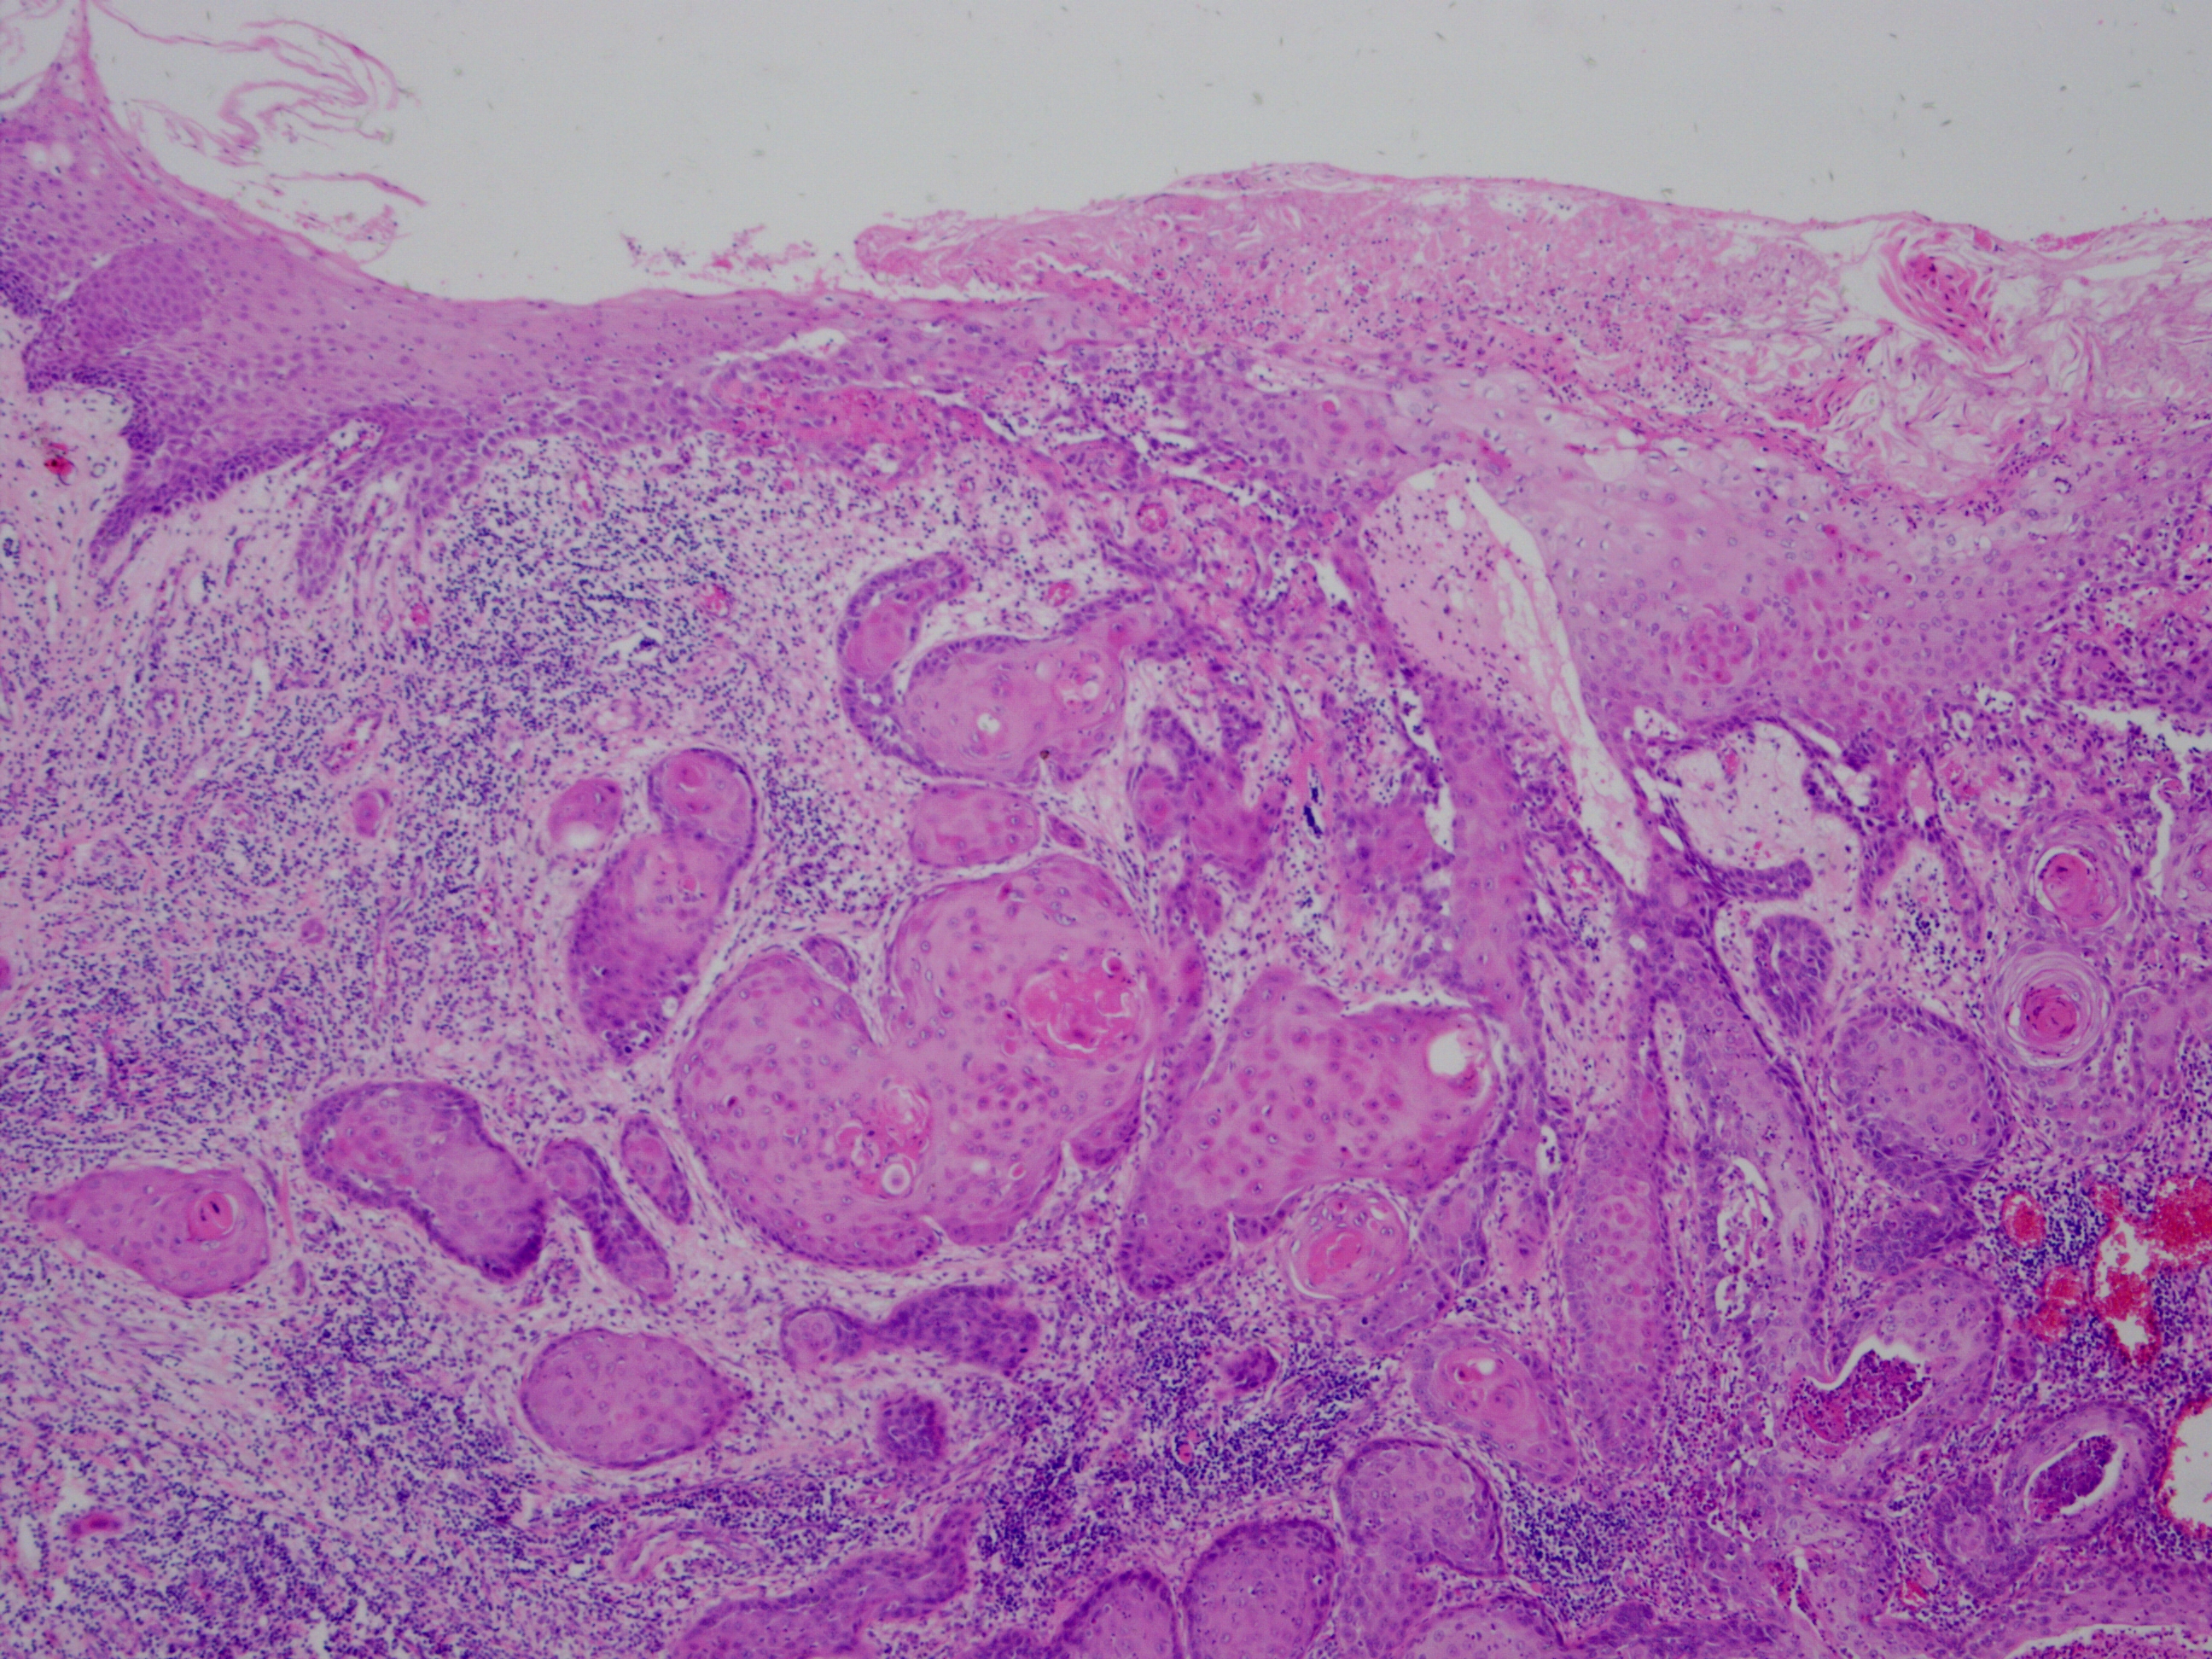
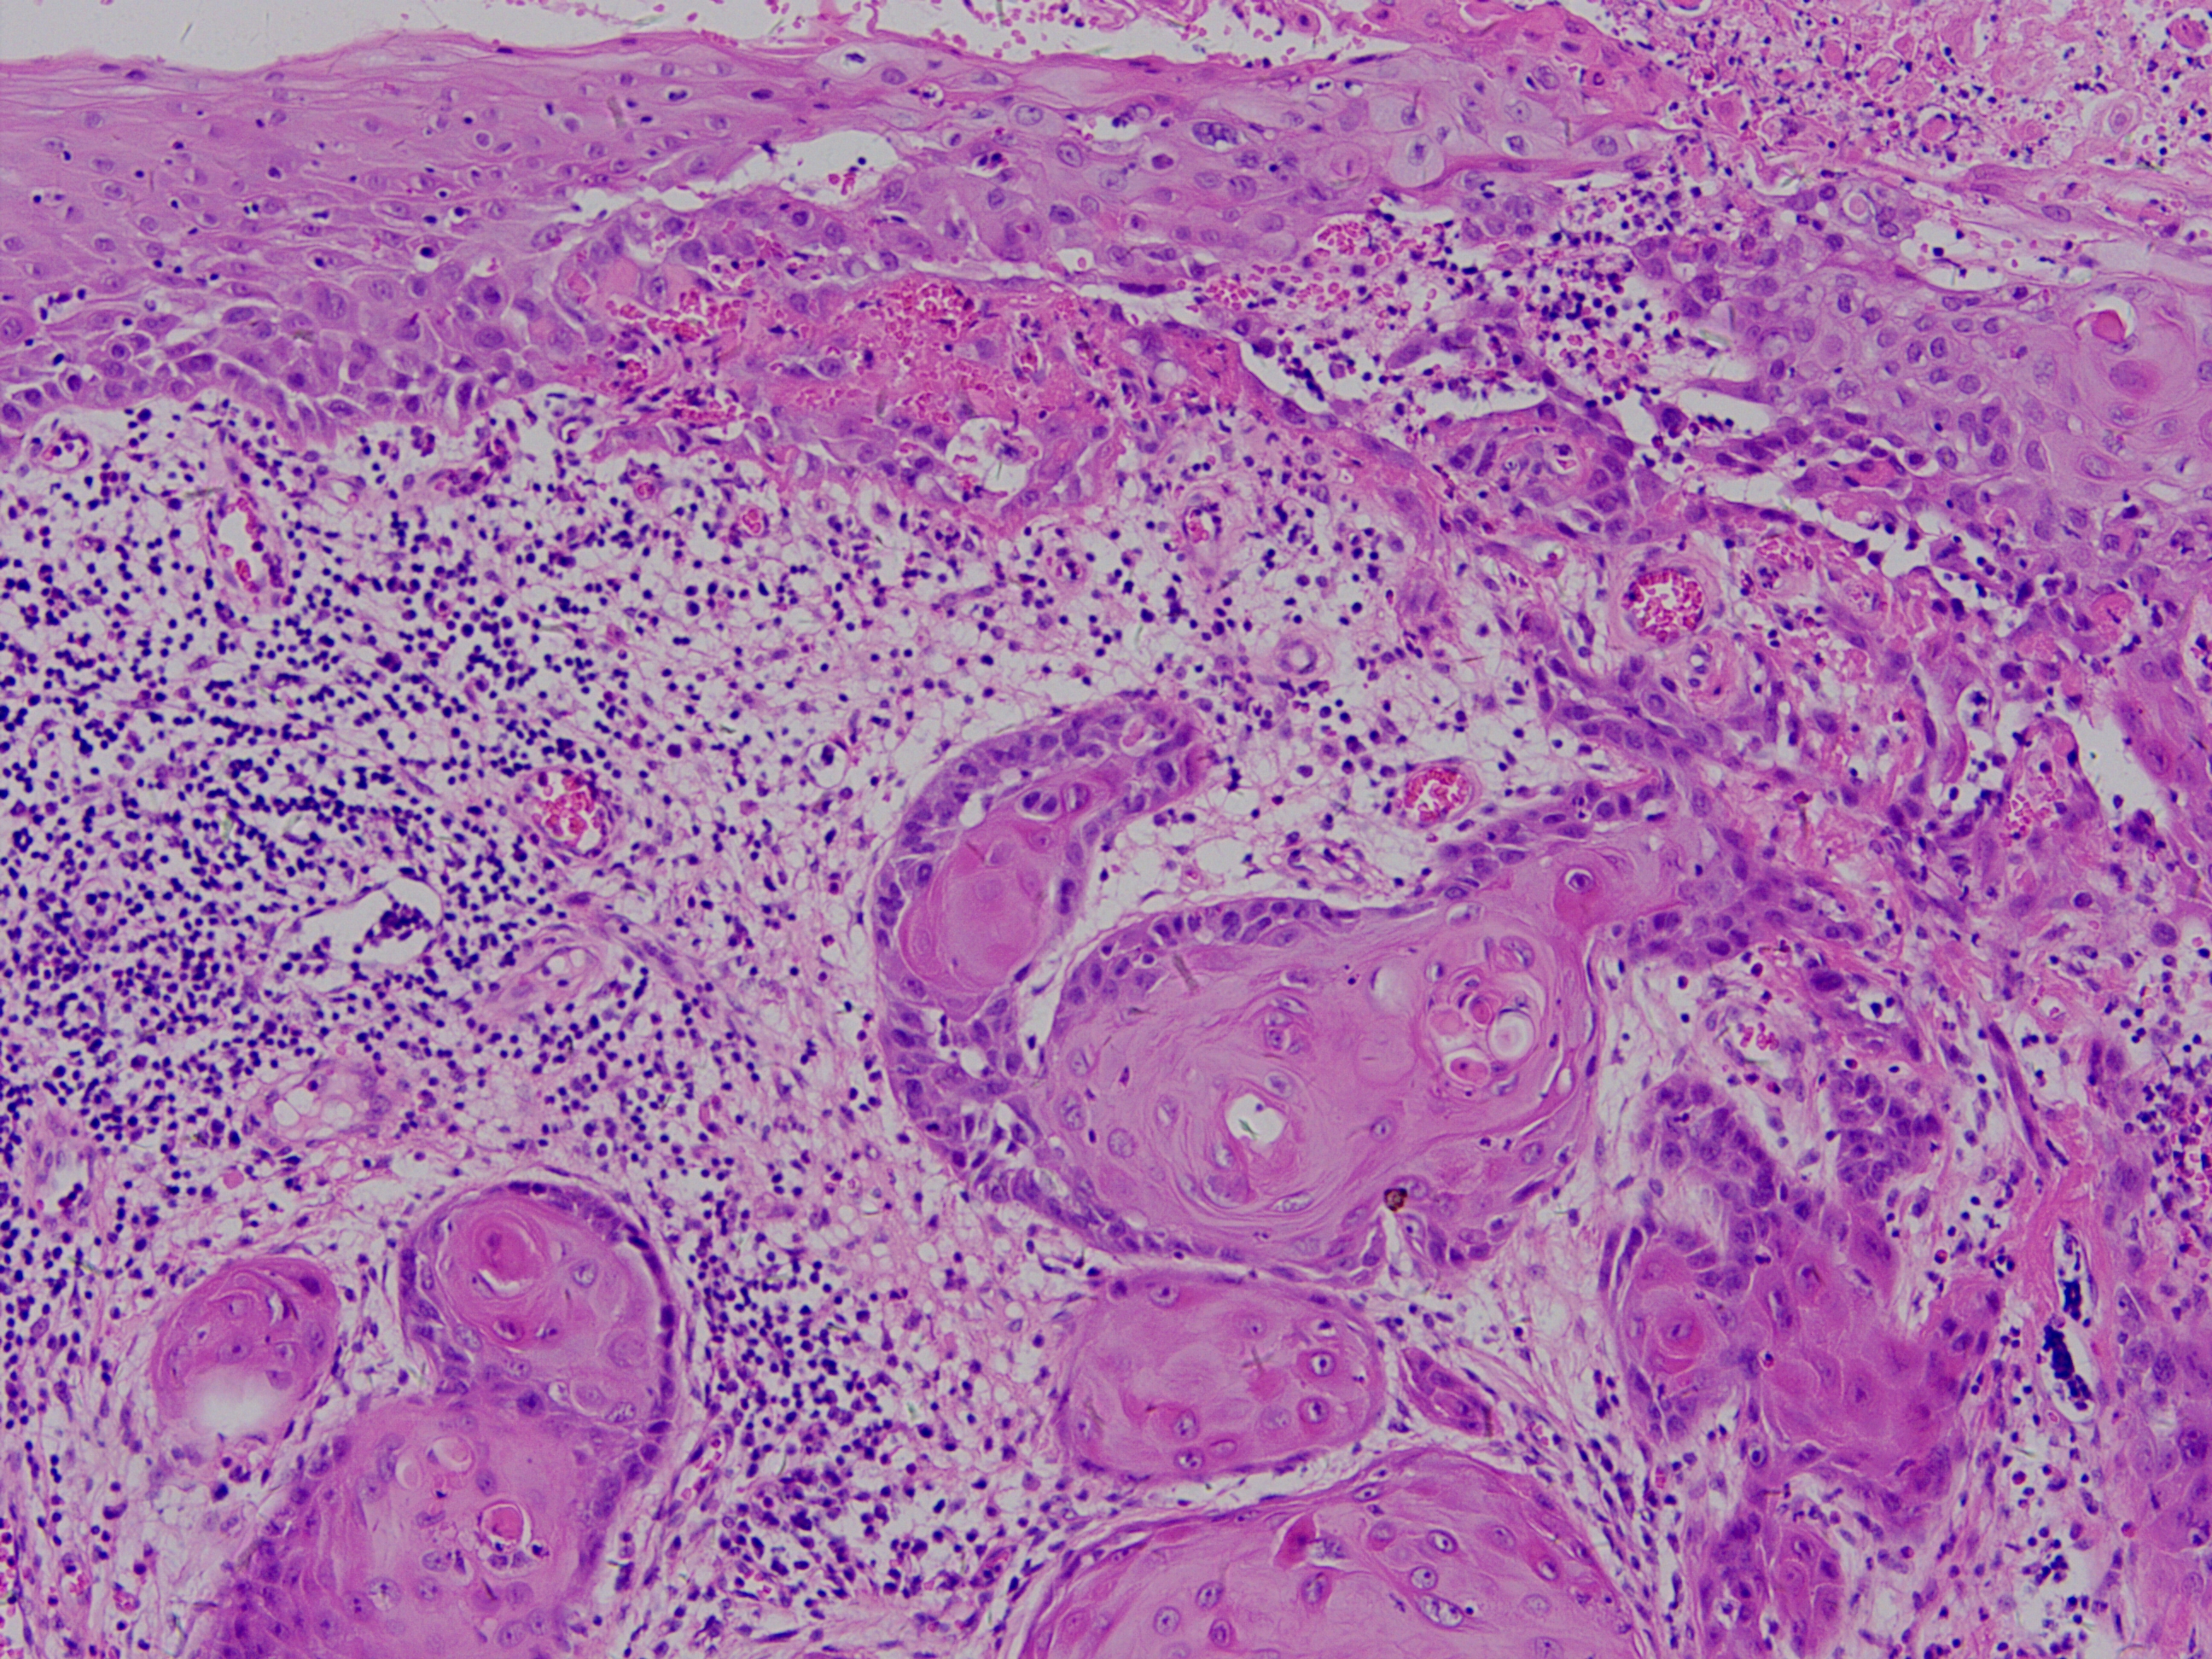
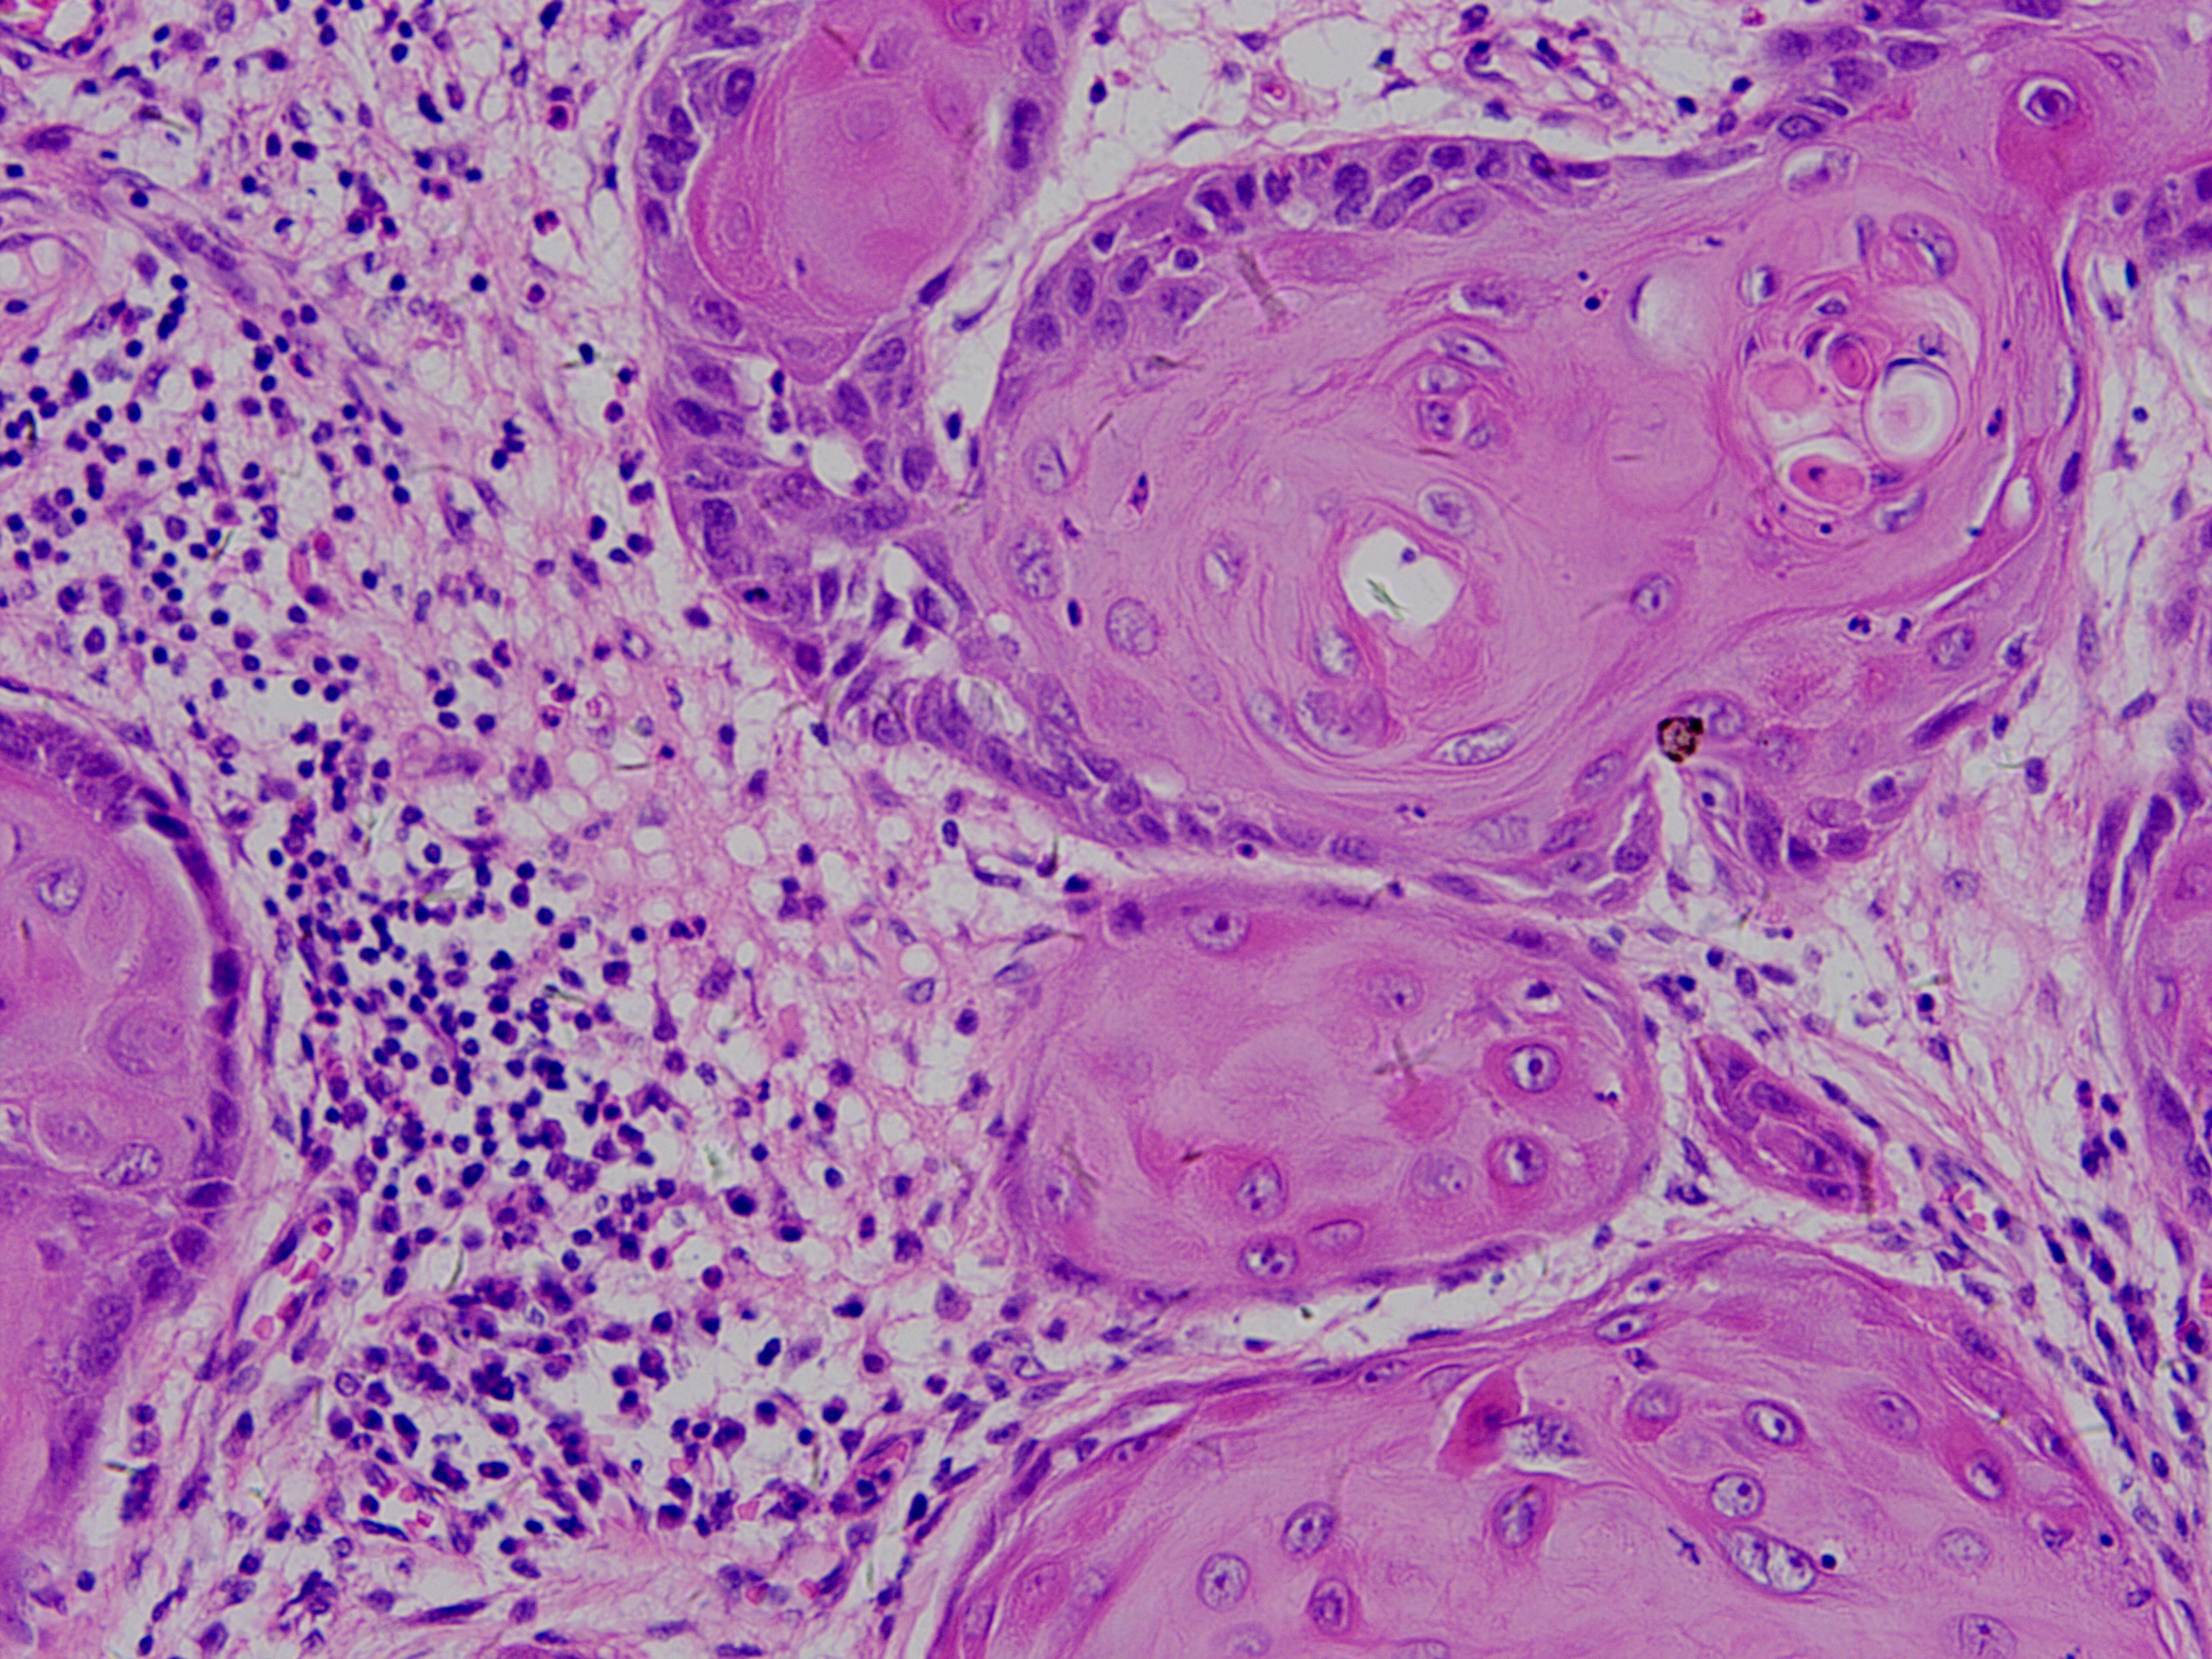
H&E-stained tissue from a patient who had surgery for a lesion of the tongue. The photos show the lesion with objectives of 4×, 10× and 20×, in that order.
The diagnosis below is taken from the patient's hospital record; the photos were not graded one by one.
{
  "diagnosis": "squamous cell carcinoma",
  "differentiation": "well differentiated"
}